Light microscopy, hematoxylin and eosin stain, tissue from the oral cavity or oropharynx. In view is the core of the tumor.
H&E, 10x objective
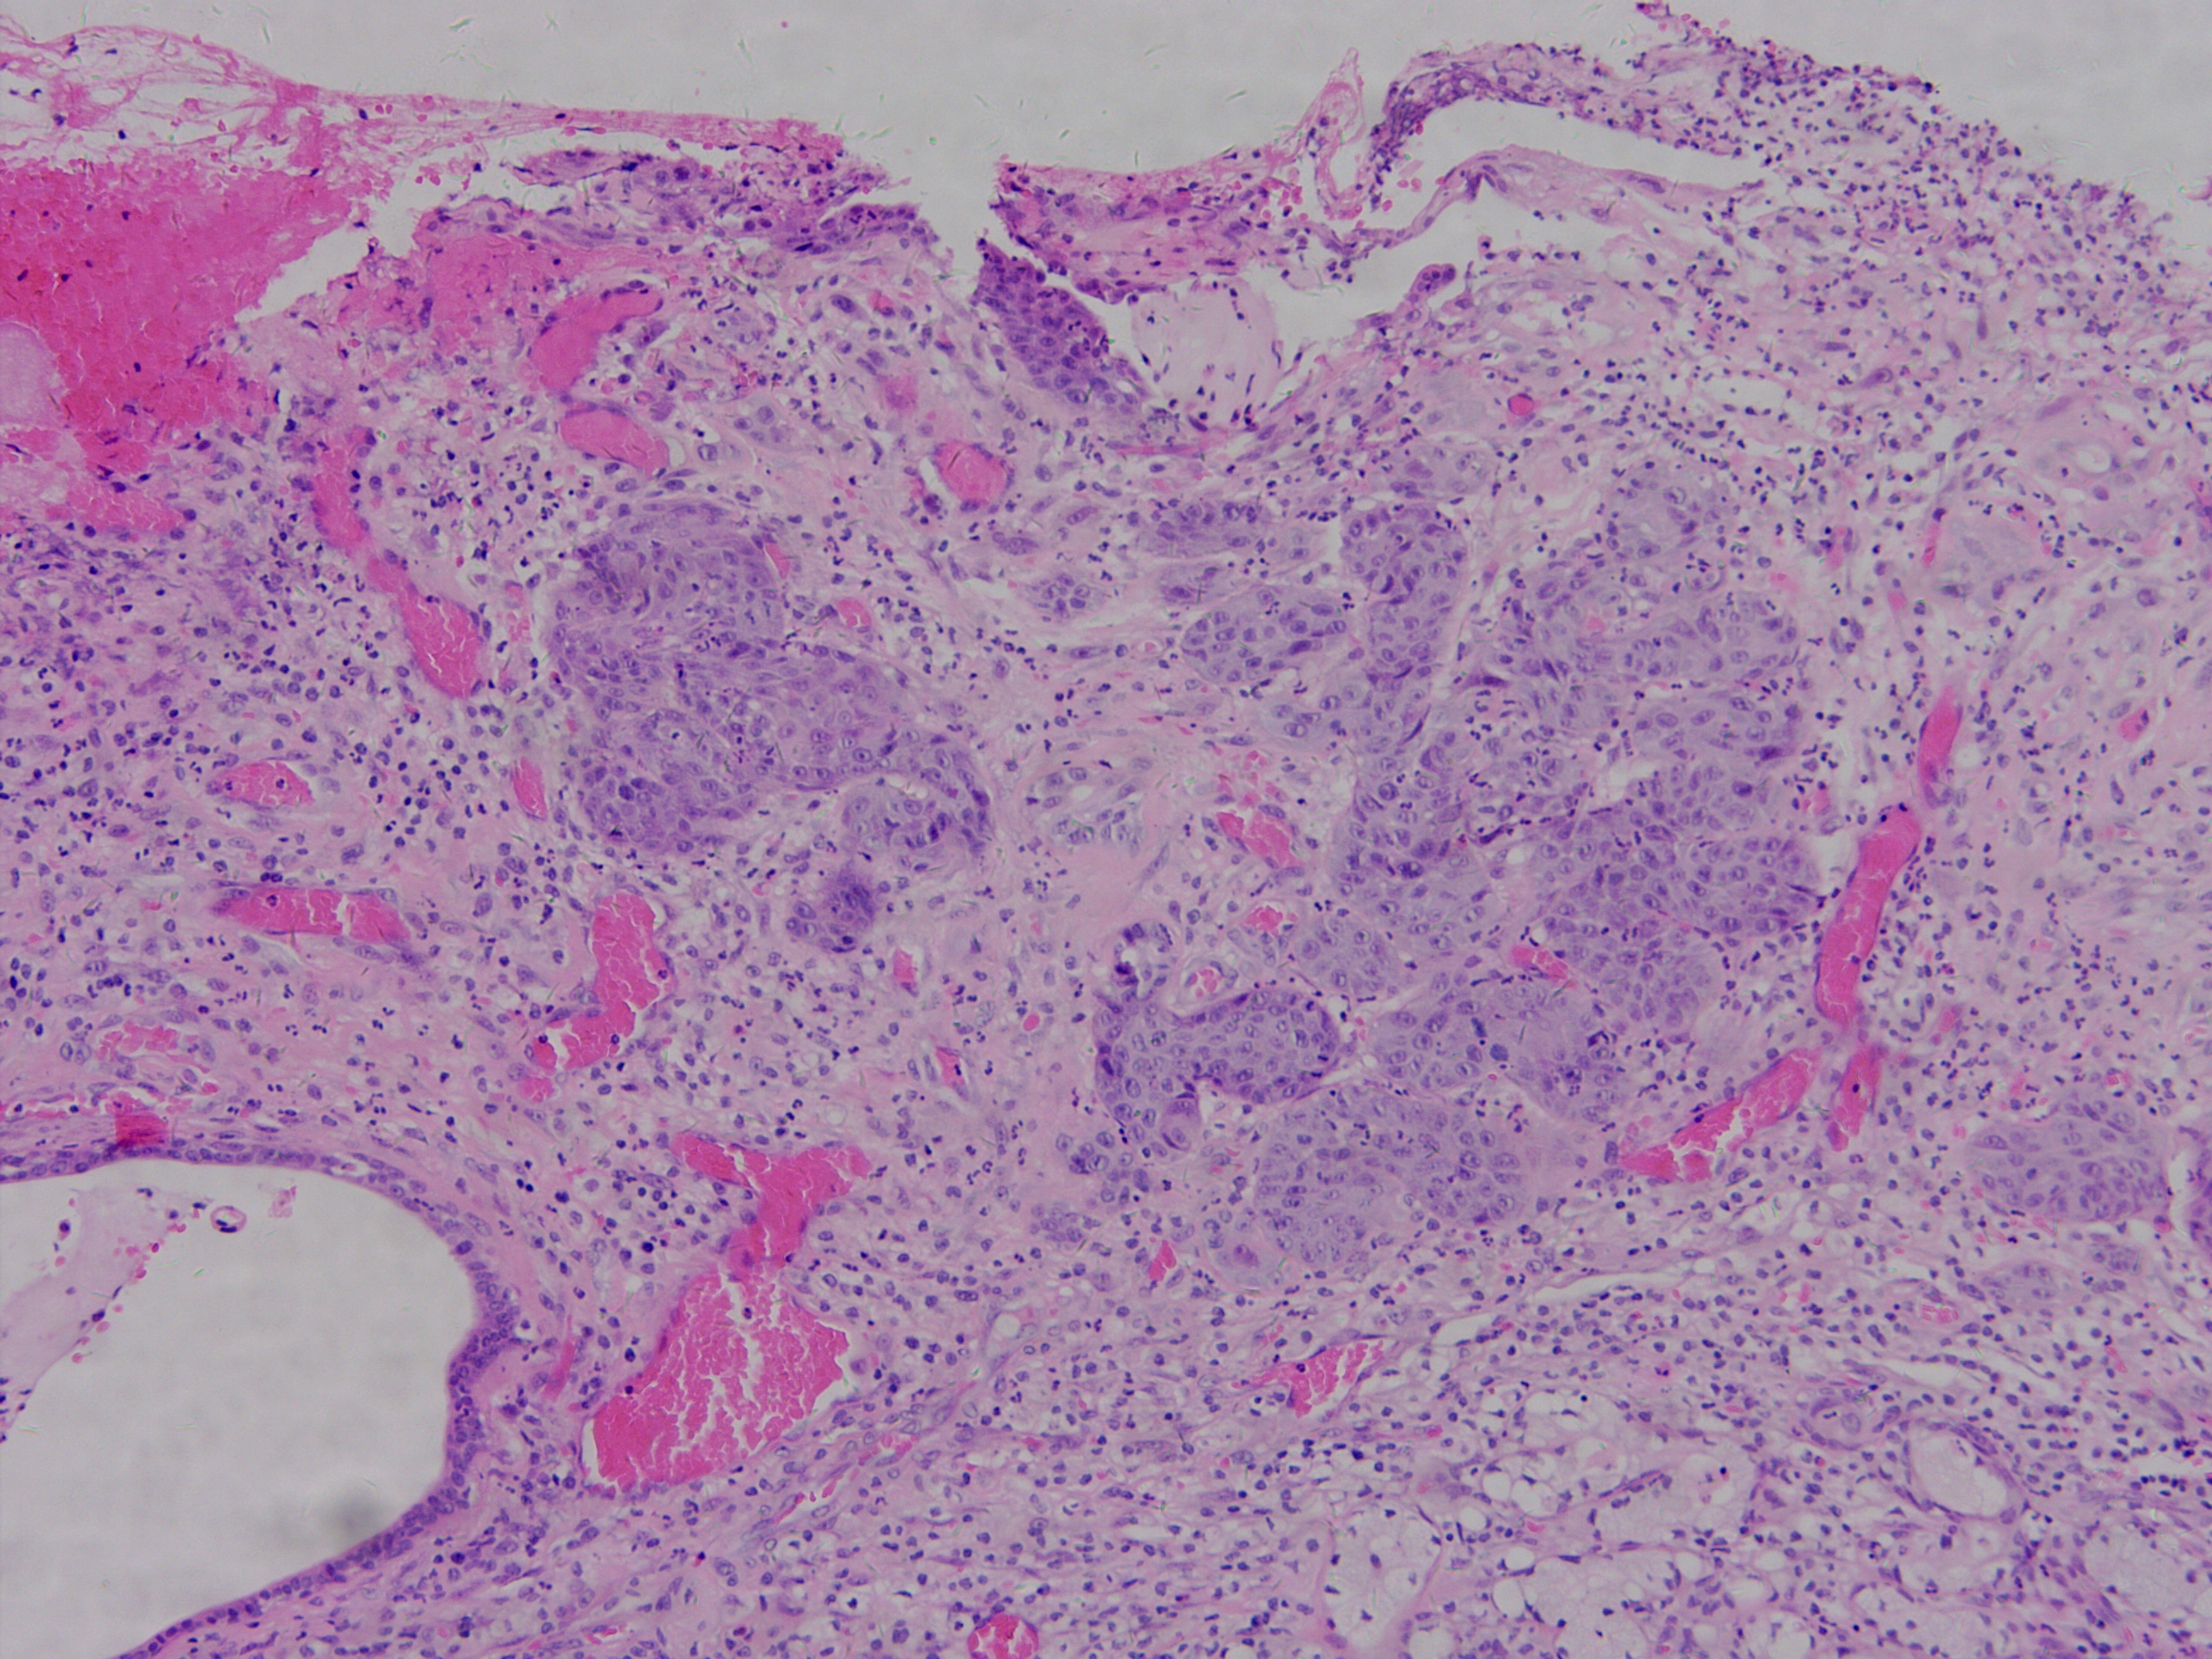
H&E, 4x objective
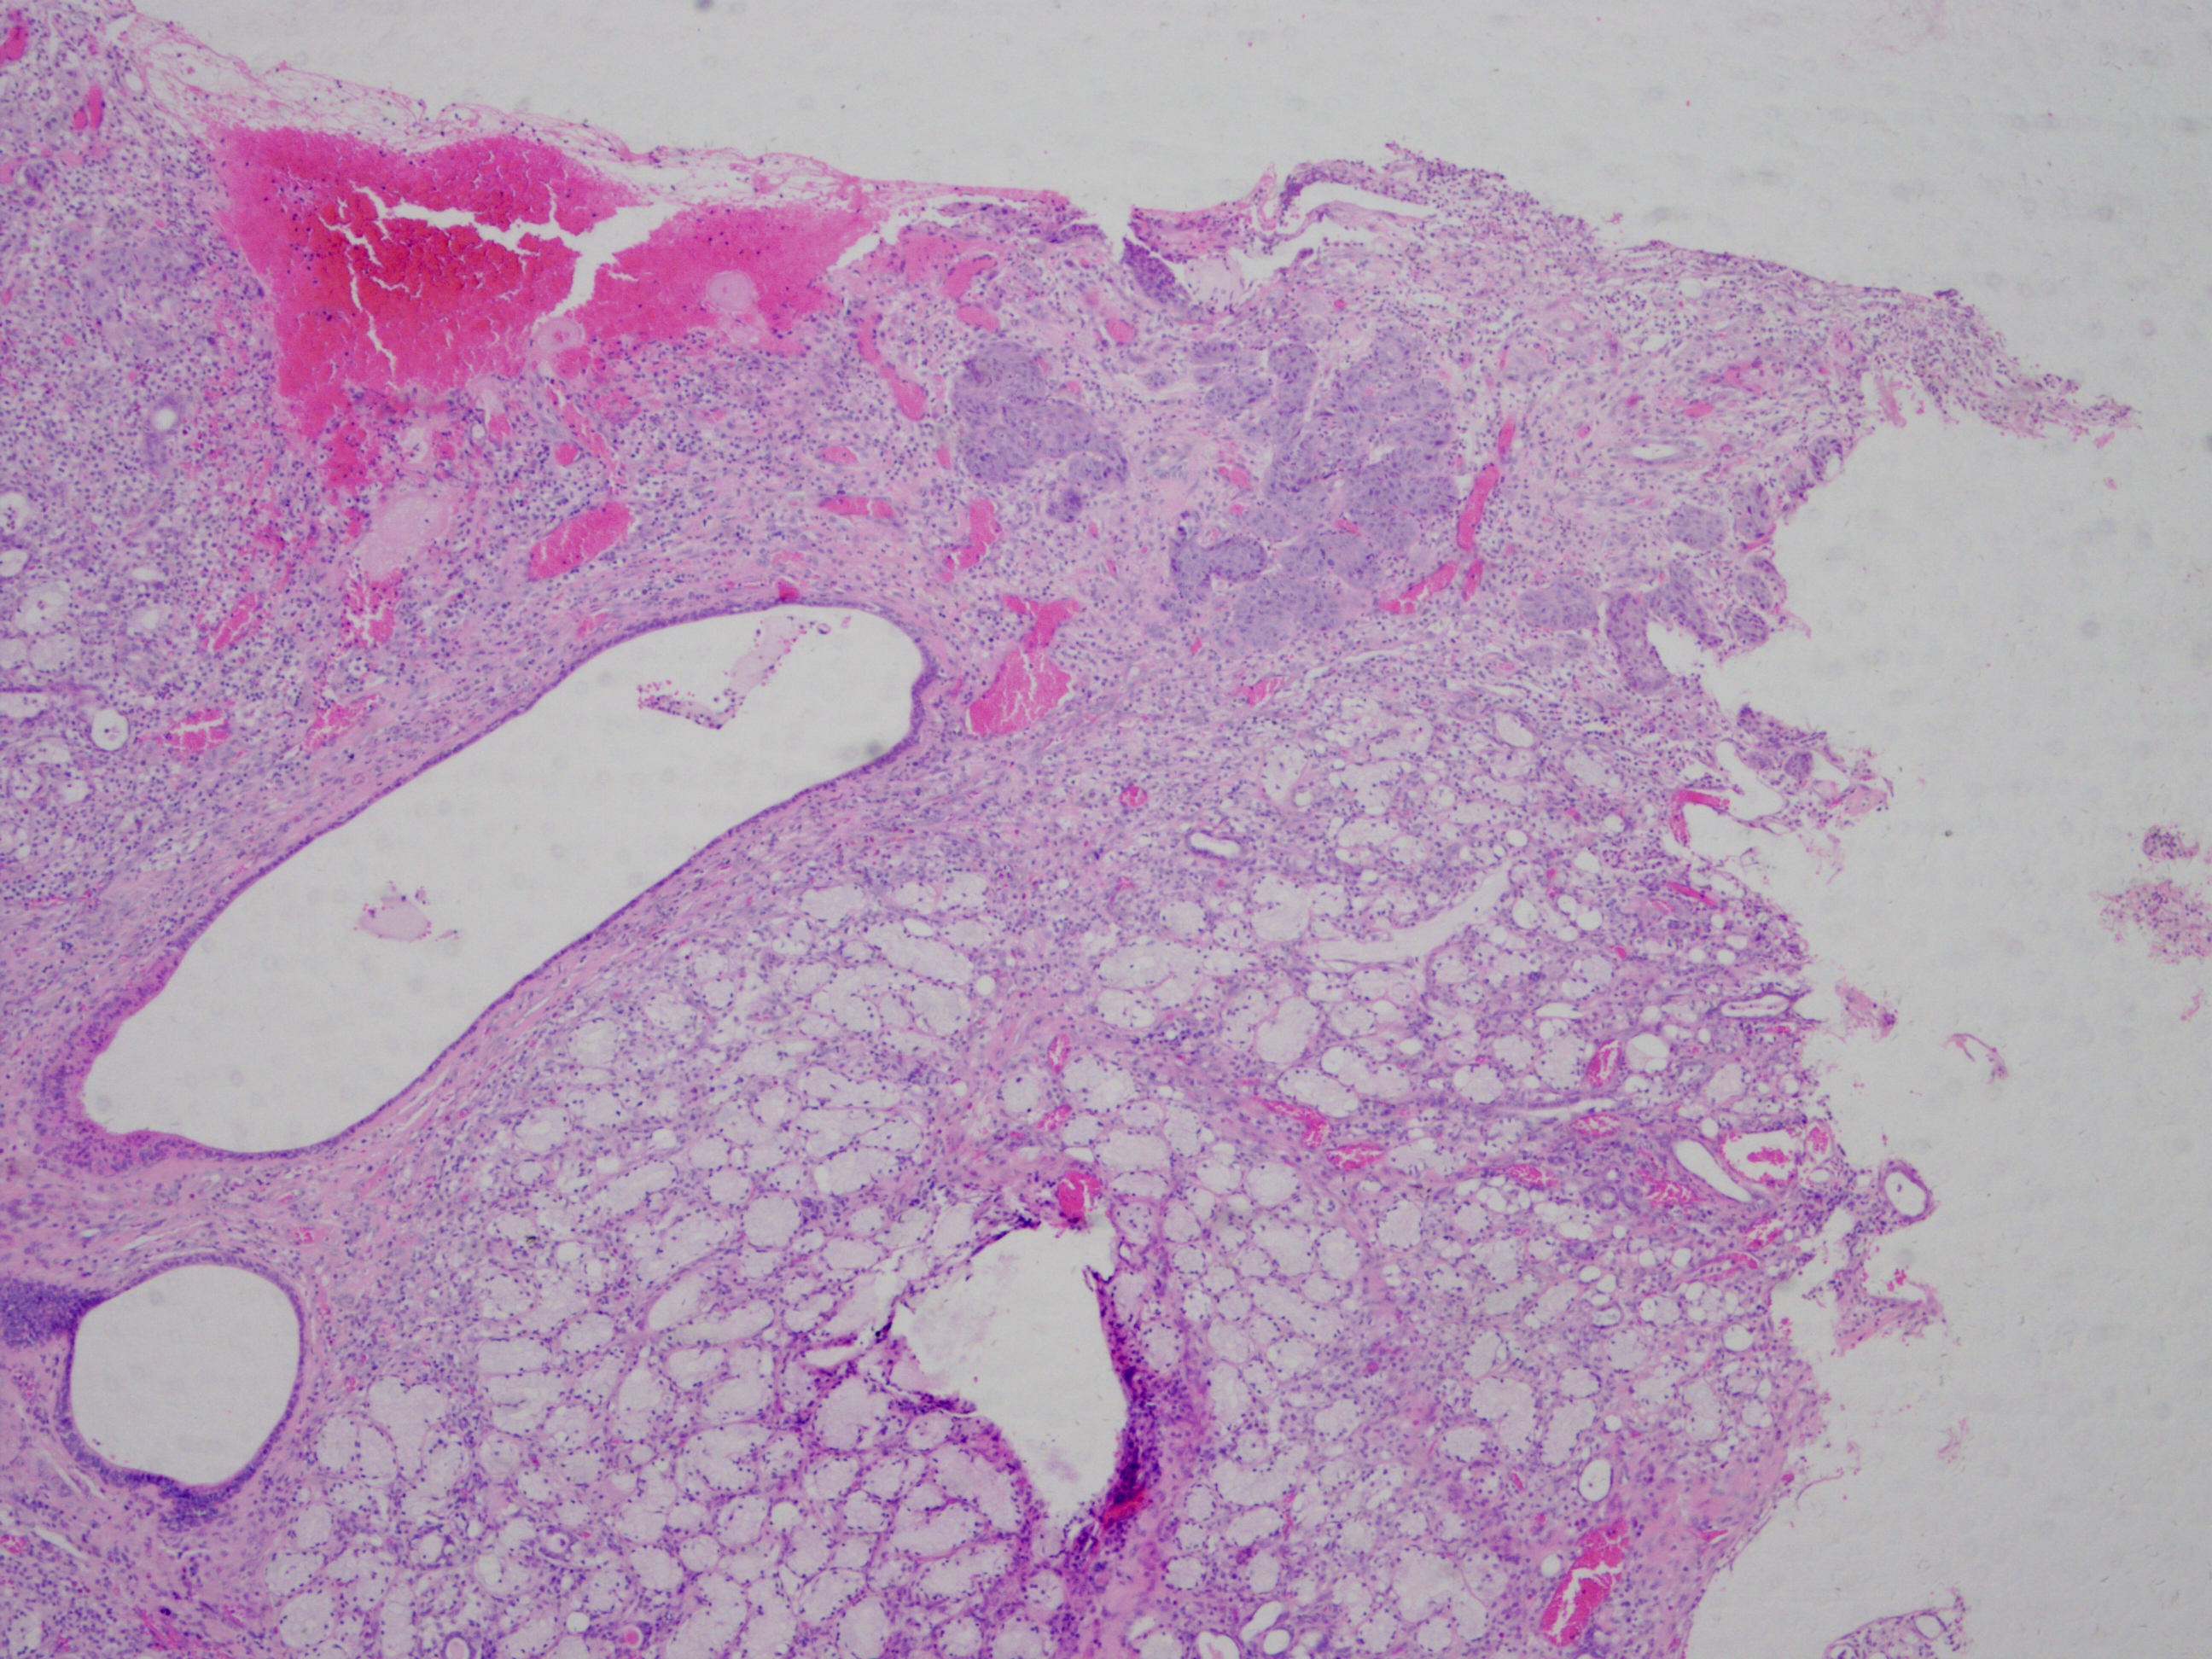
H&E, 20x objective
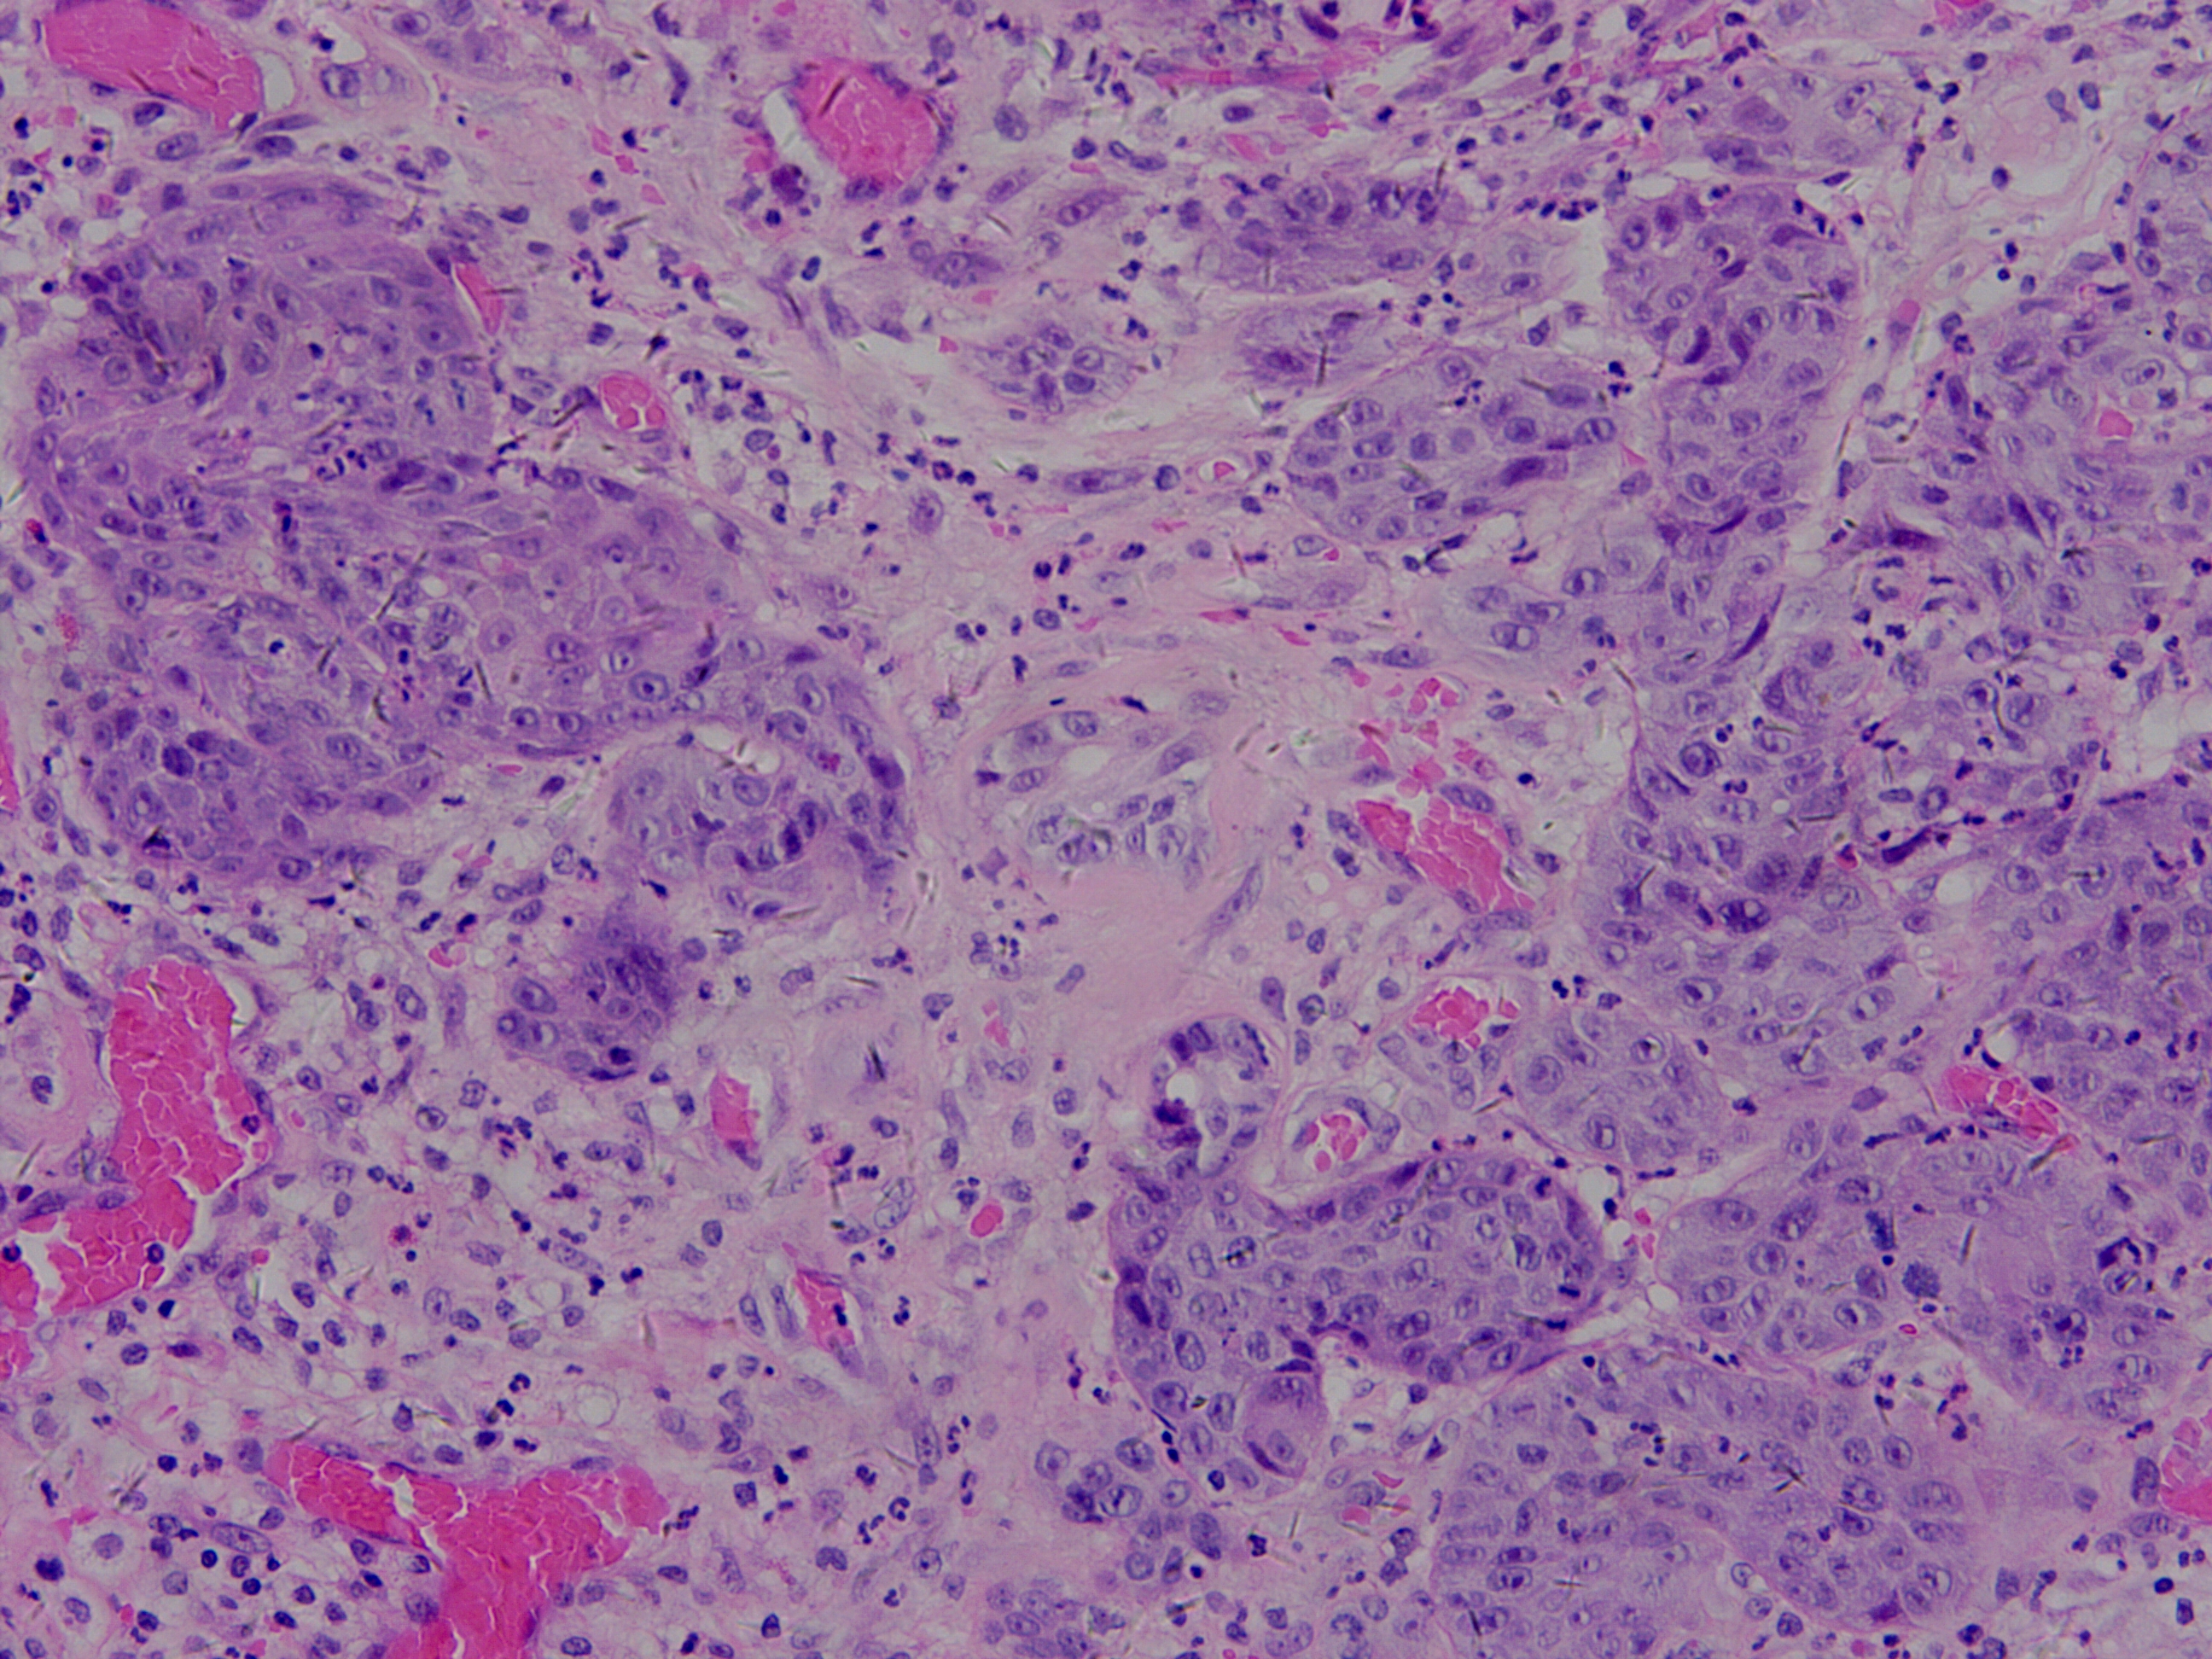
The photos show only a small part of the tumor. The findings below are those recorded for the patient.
Diagnosis: squamous cell carcinoma
Differentiation: moderately differentiated
Perineural invasion: none recorded
Vascular invasion: none recorded
Resection margin: negative